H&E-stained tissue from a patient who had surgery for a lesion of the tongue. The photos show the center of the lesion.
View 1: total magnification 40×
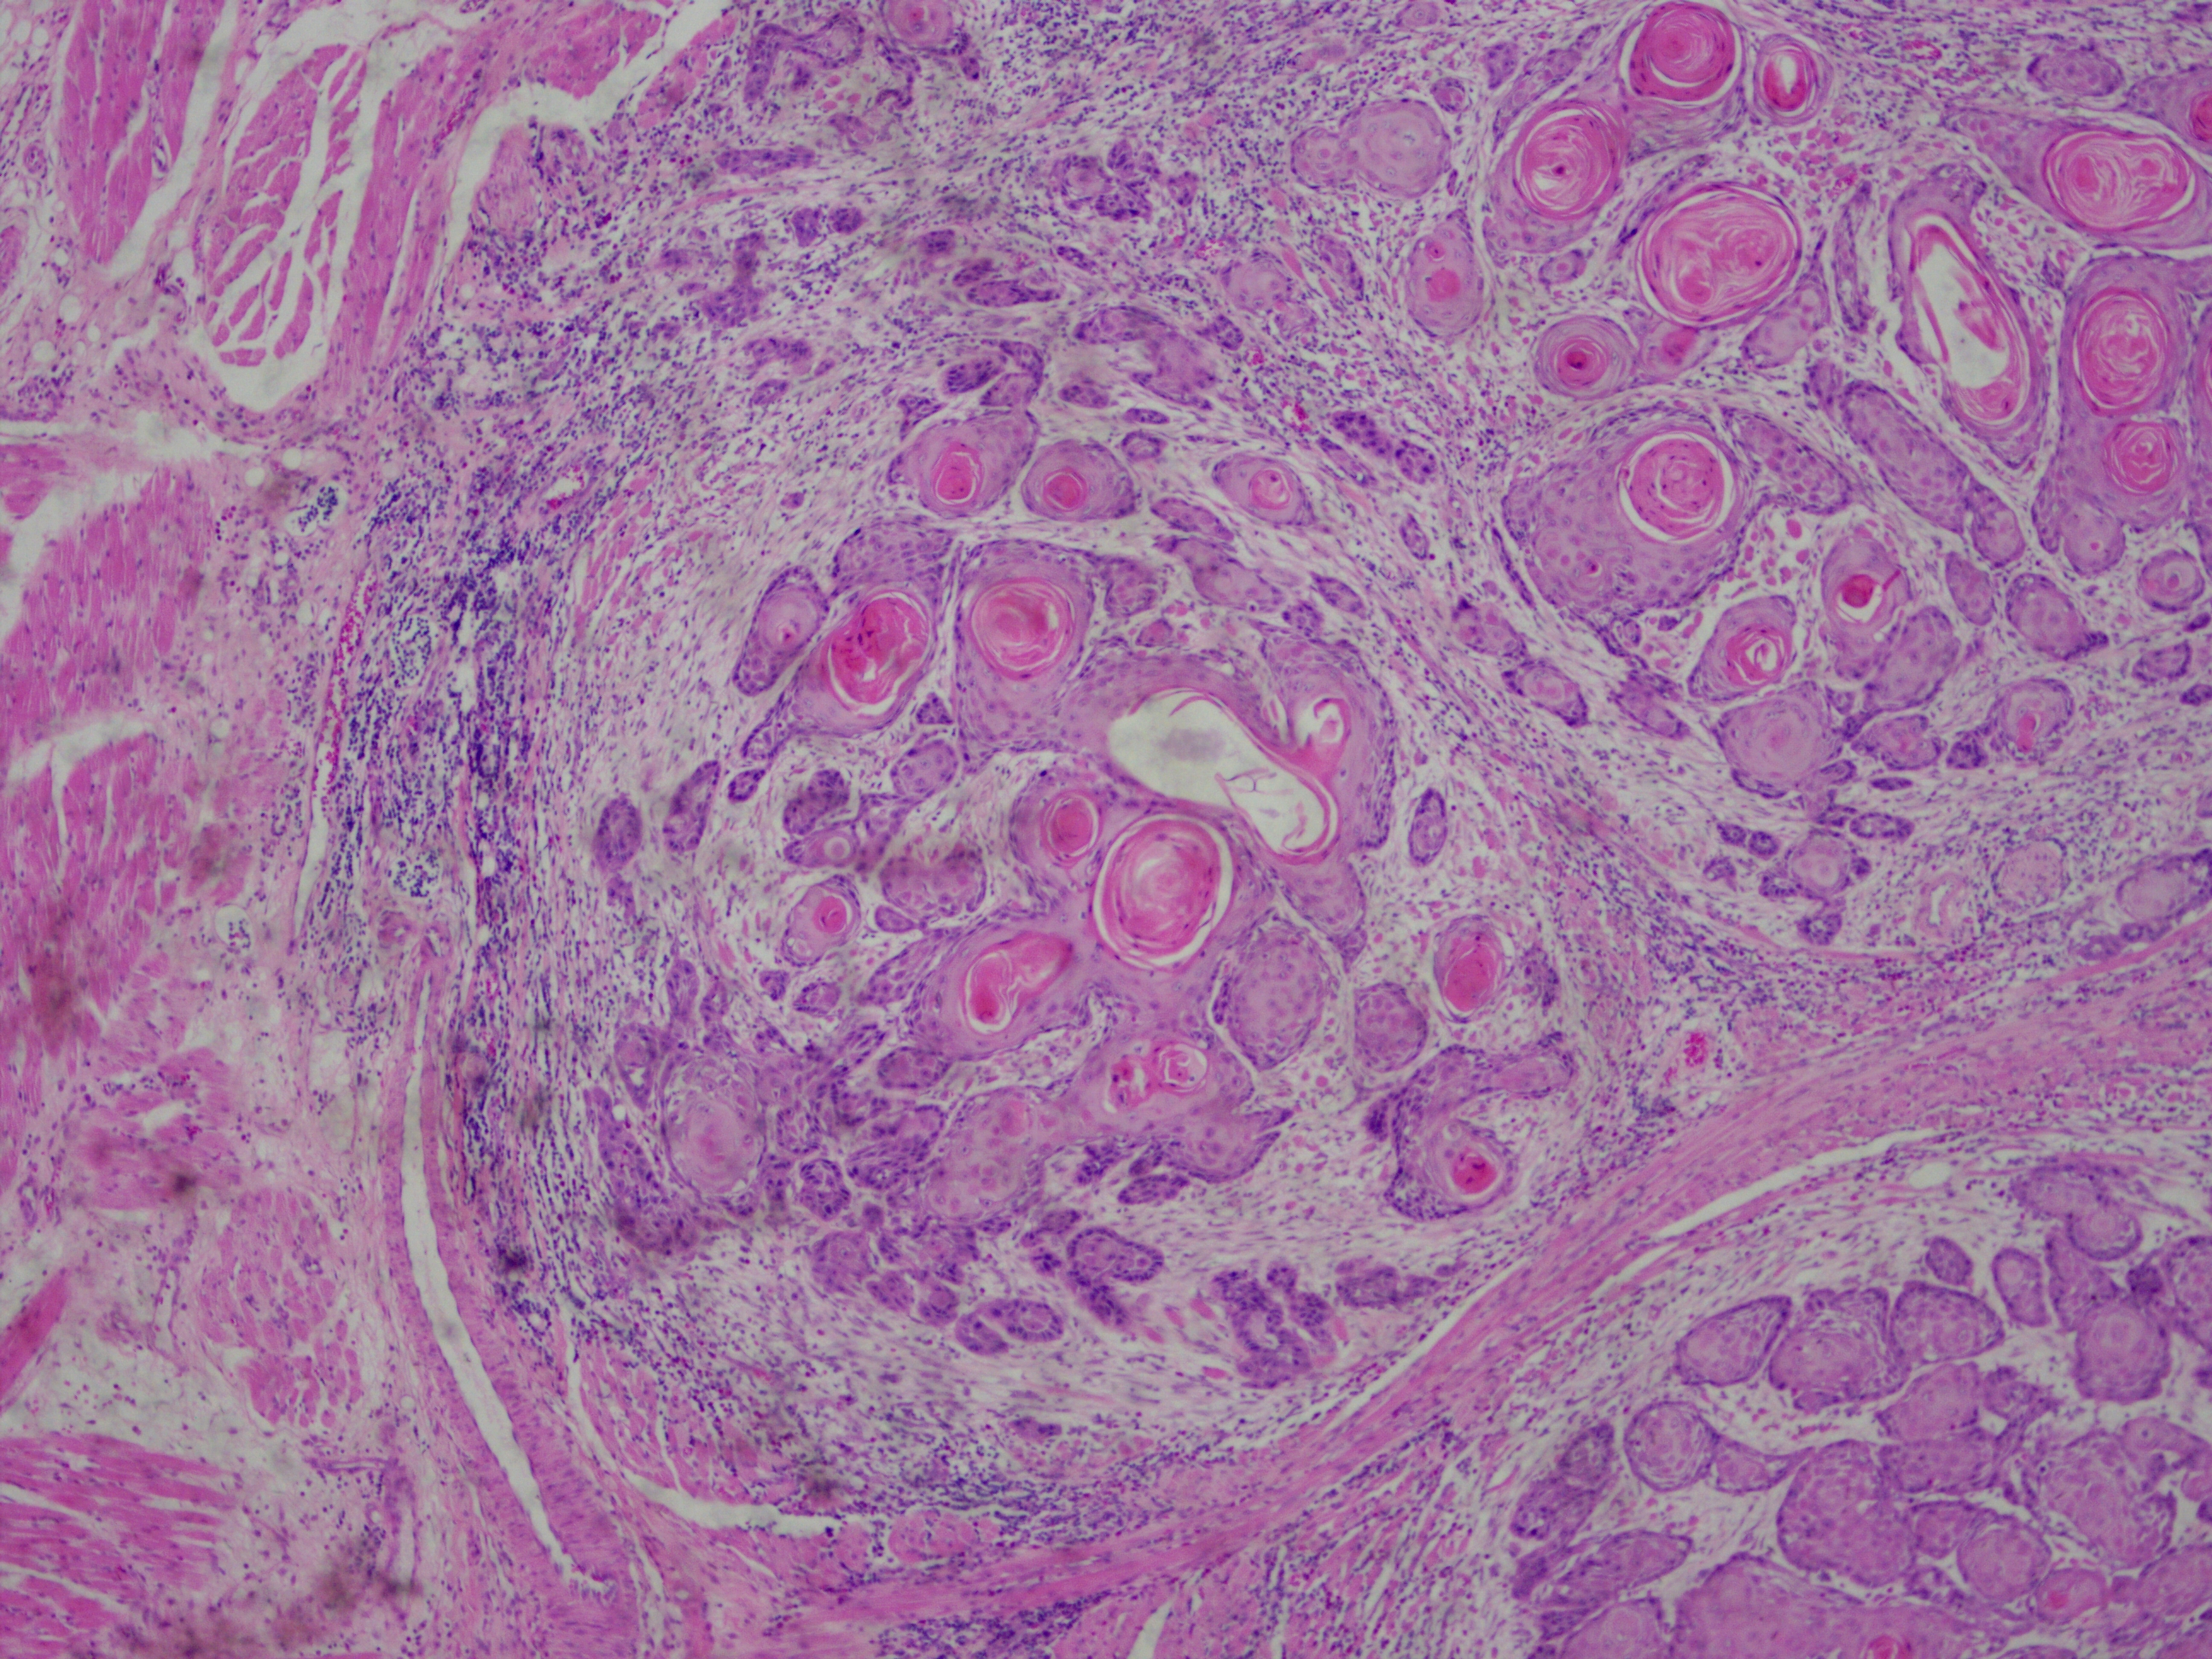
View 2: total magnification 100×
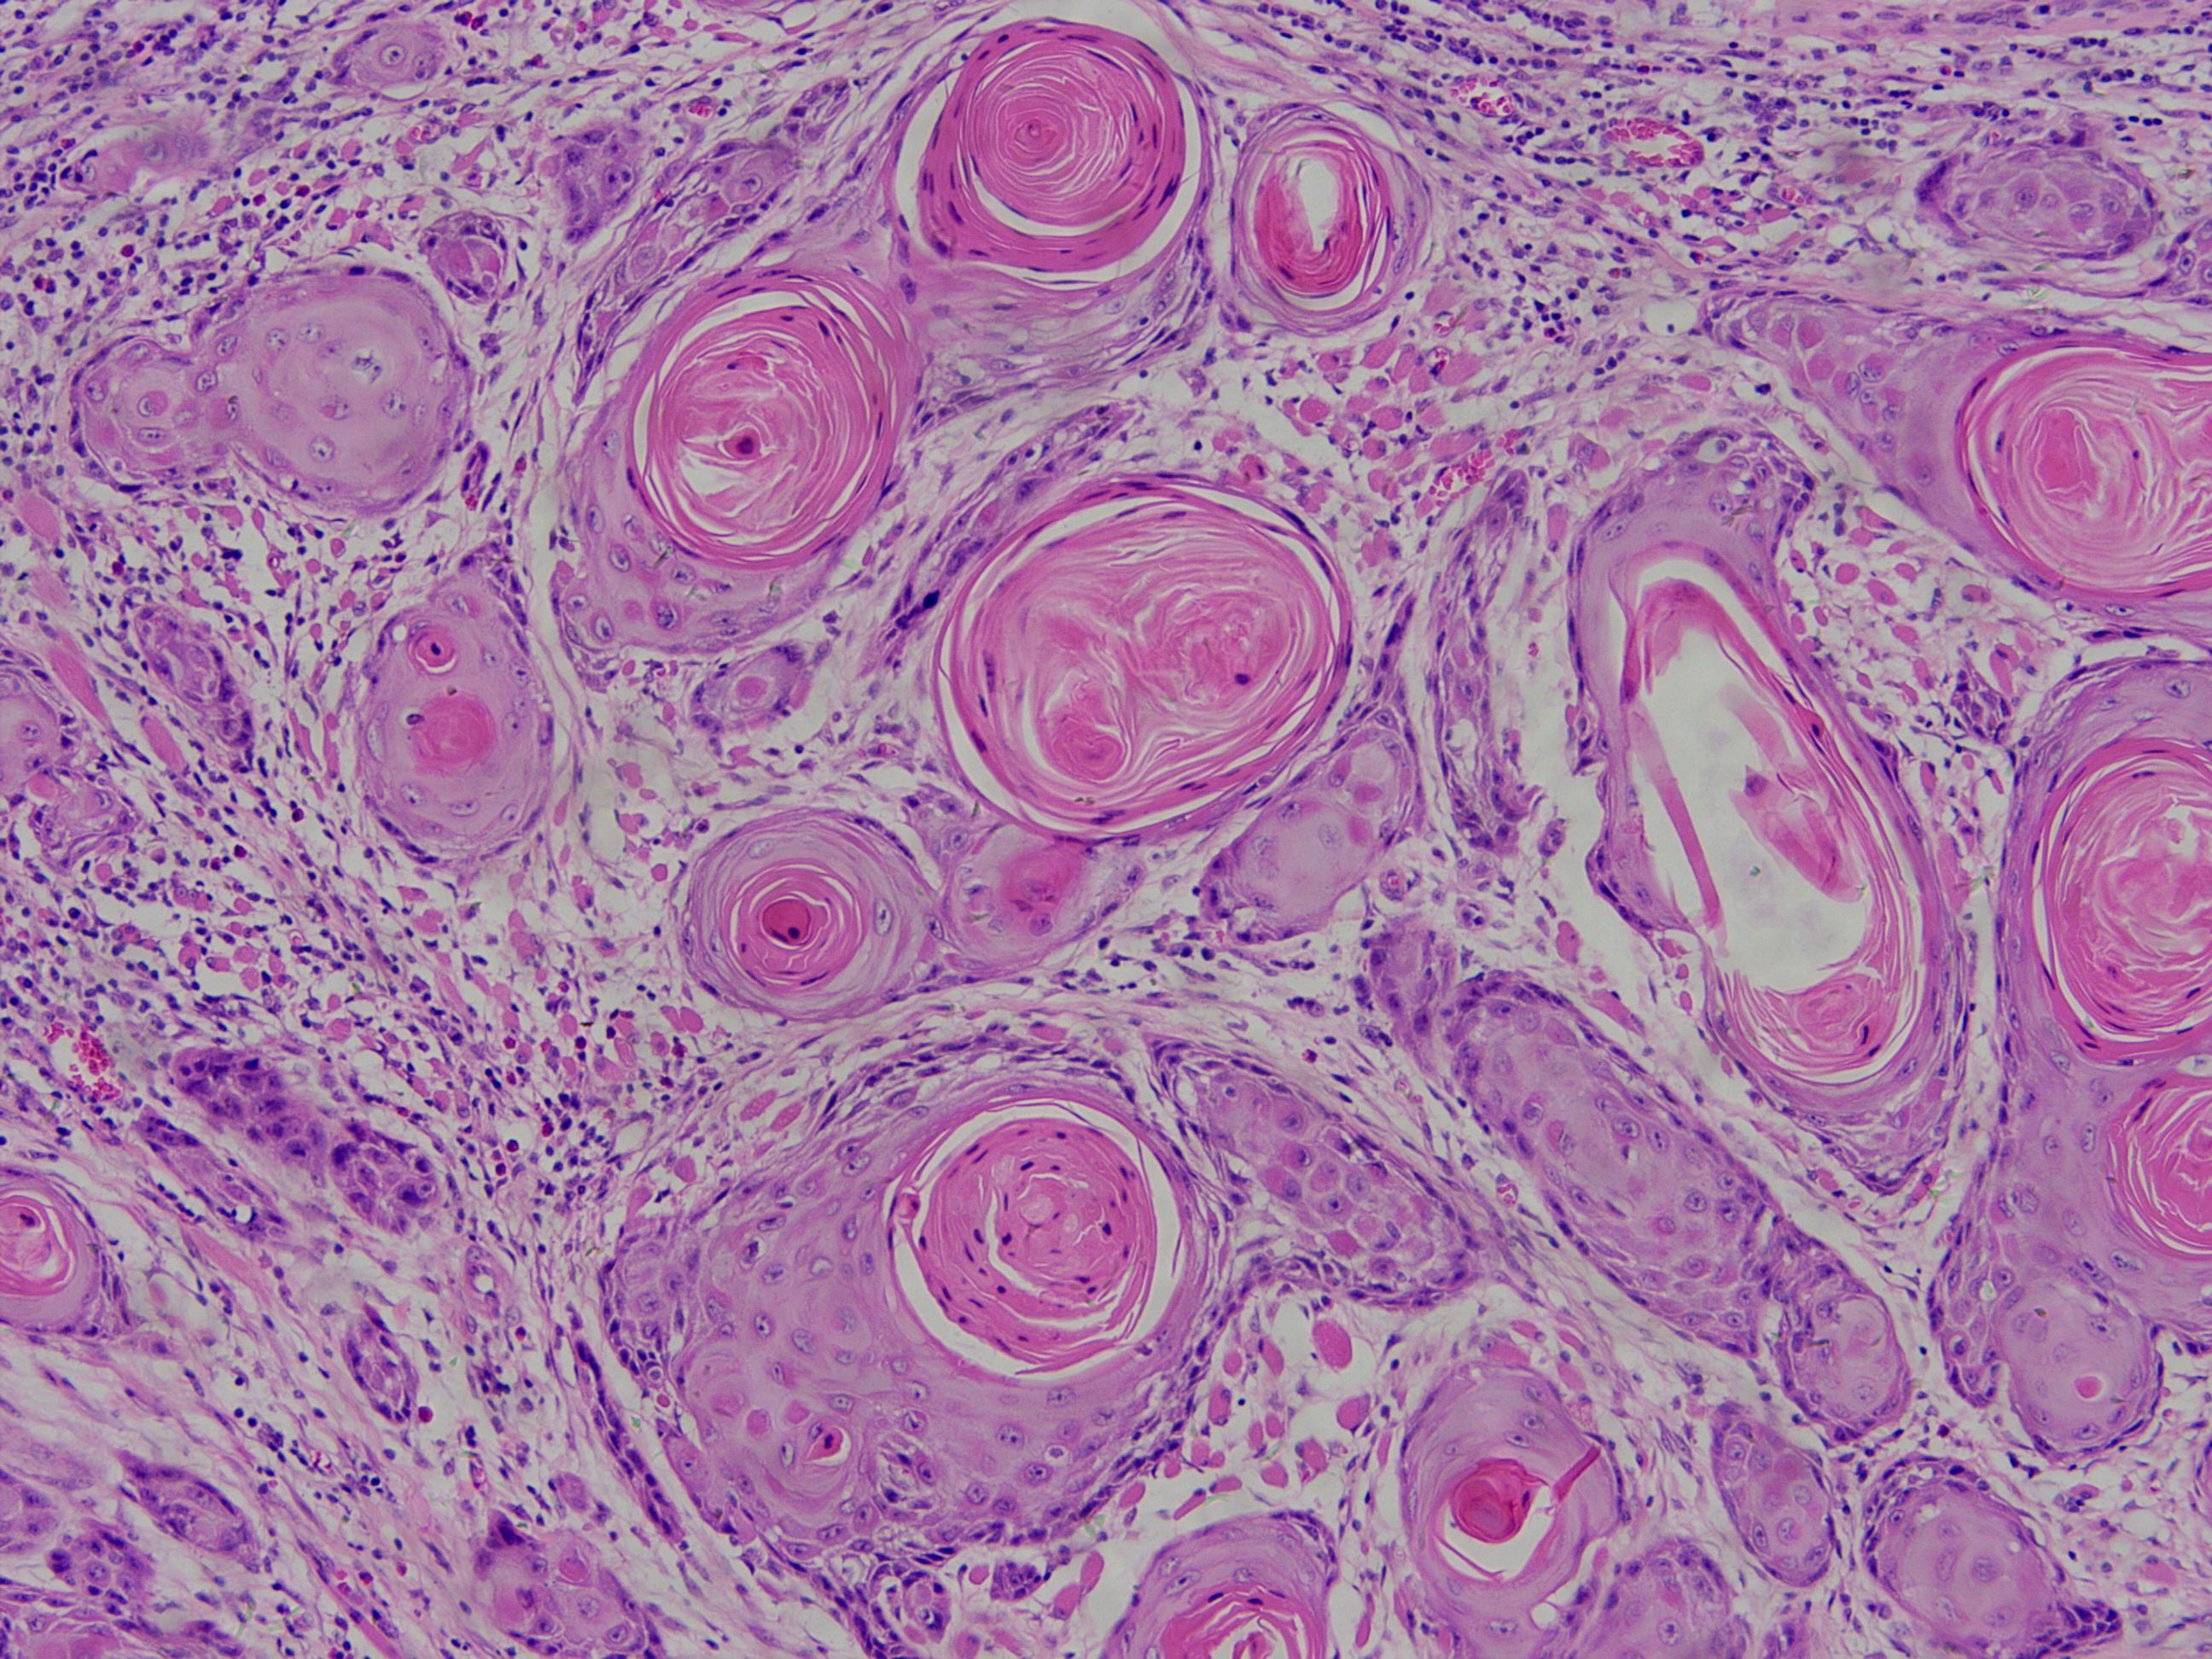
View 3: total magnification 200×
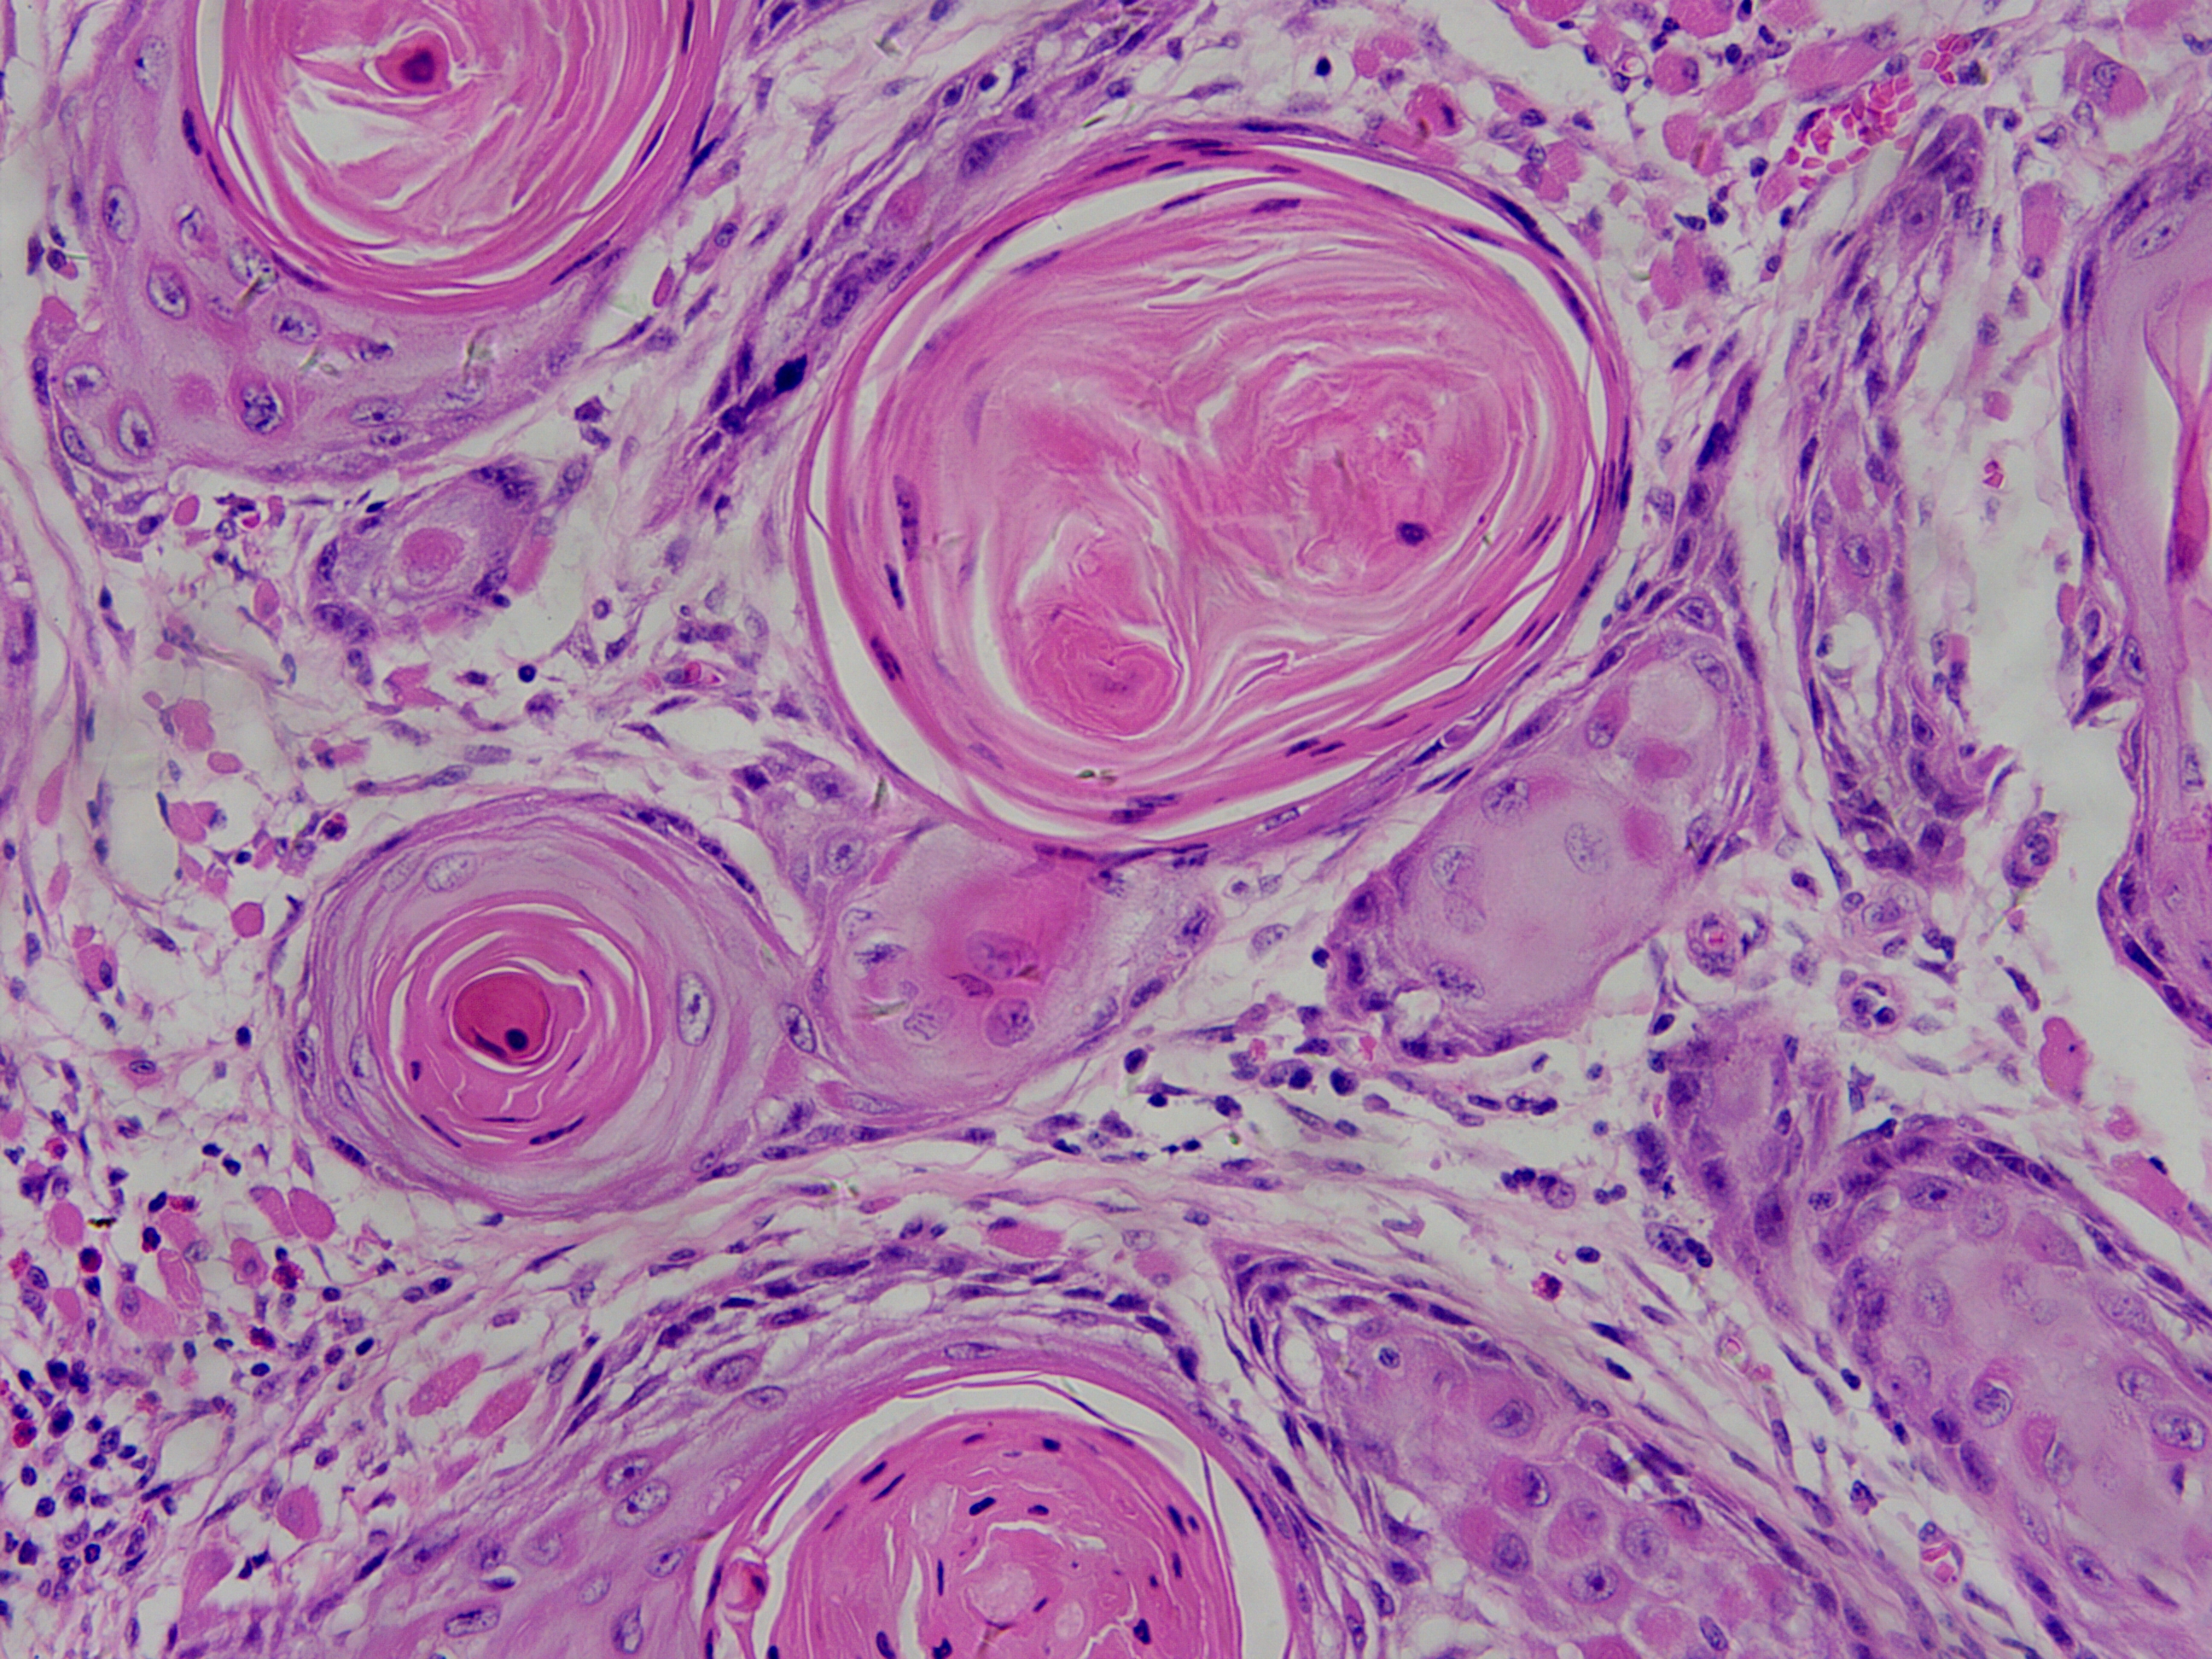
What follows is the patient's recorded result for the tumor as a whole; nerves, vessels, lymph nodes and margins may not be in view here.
Diagnosis: squamous cell carcinoma
Histologic grade: well differentiated
Perineural invasion: not recorded
Vascular invasion: not recorded
Lymph node metastasis: not recorded
Surgical margin: clear of tumor